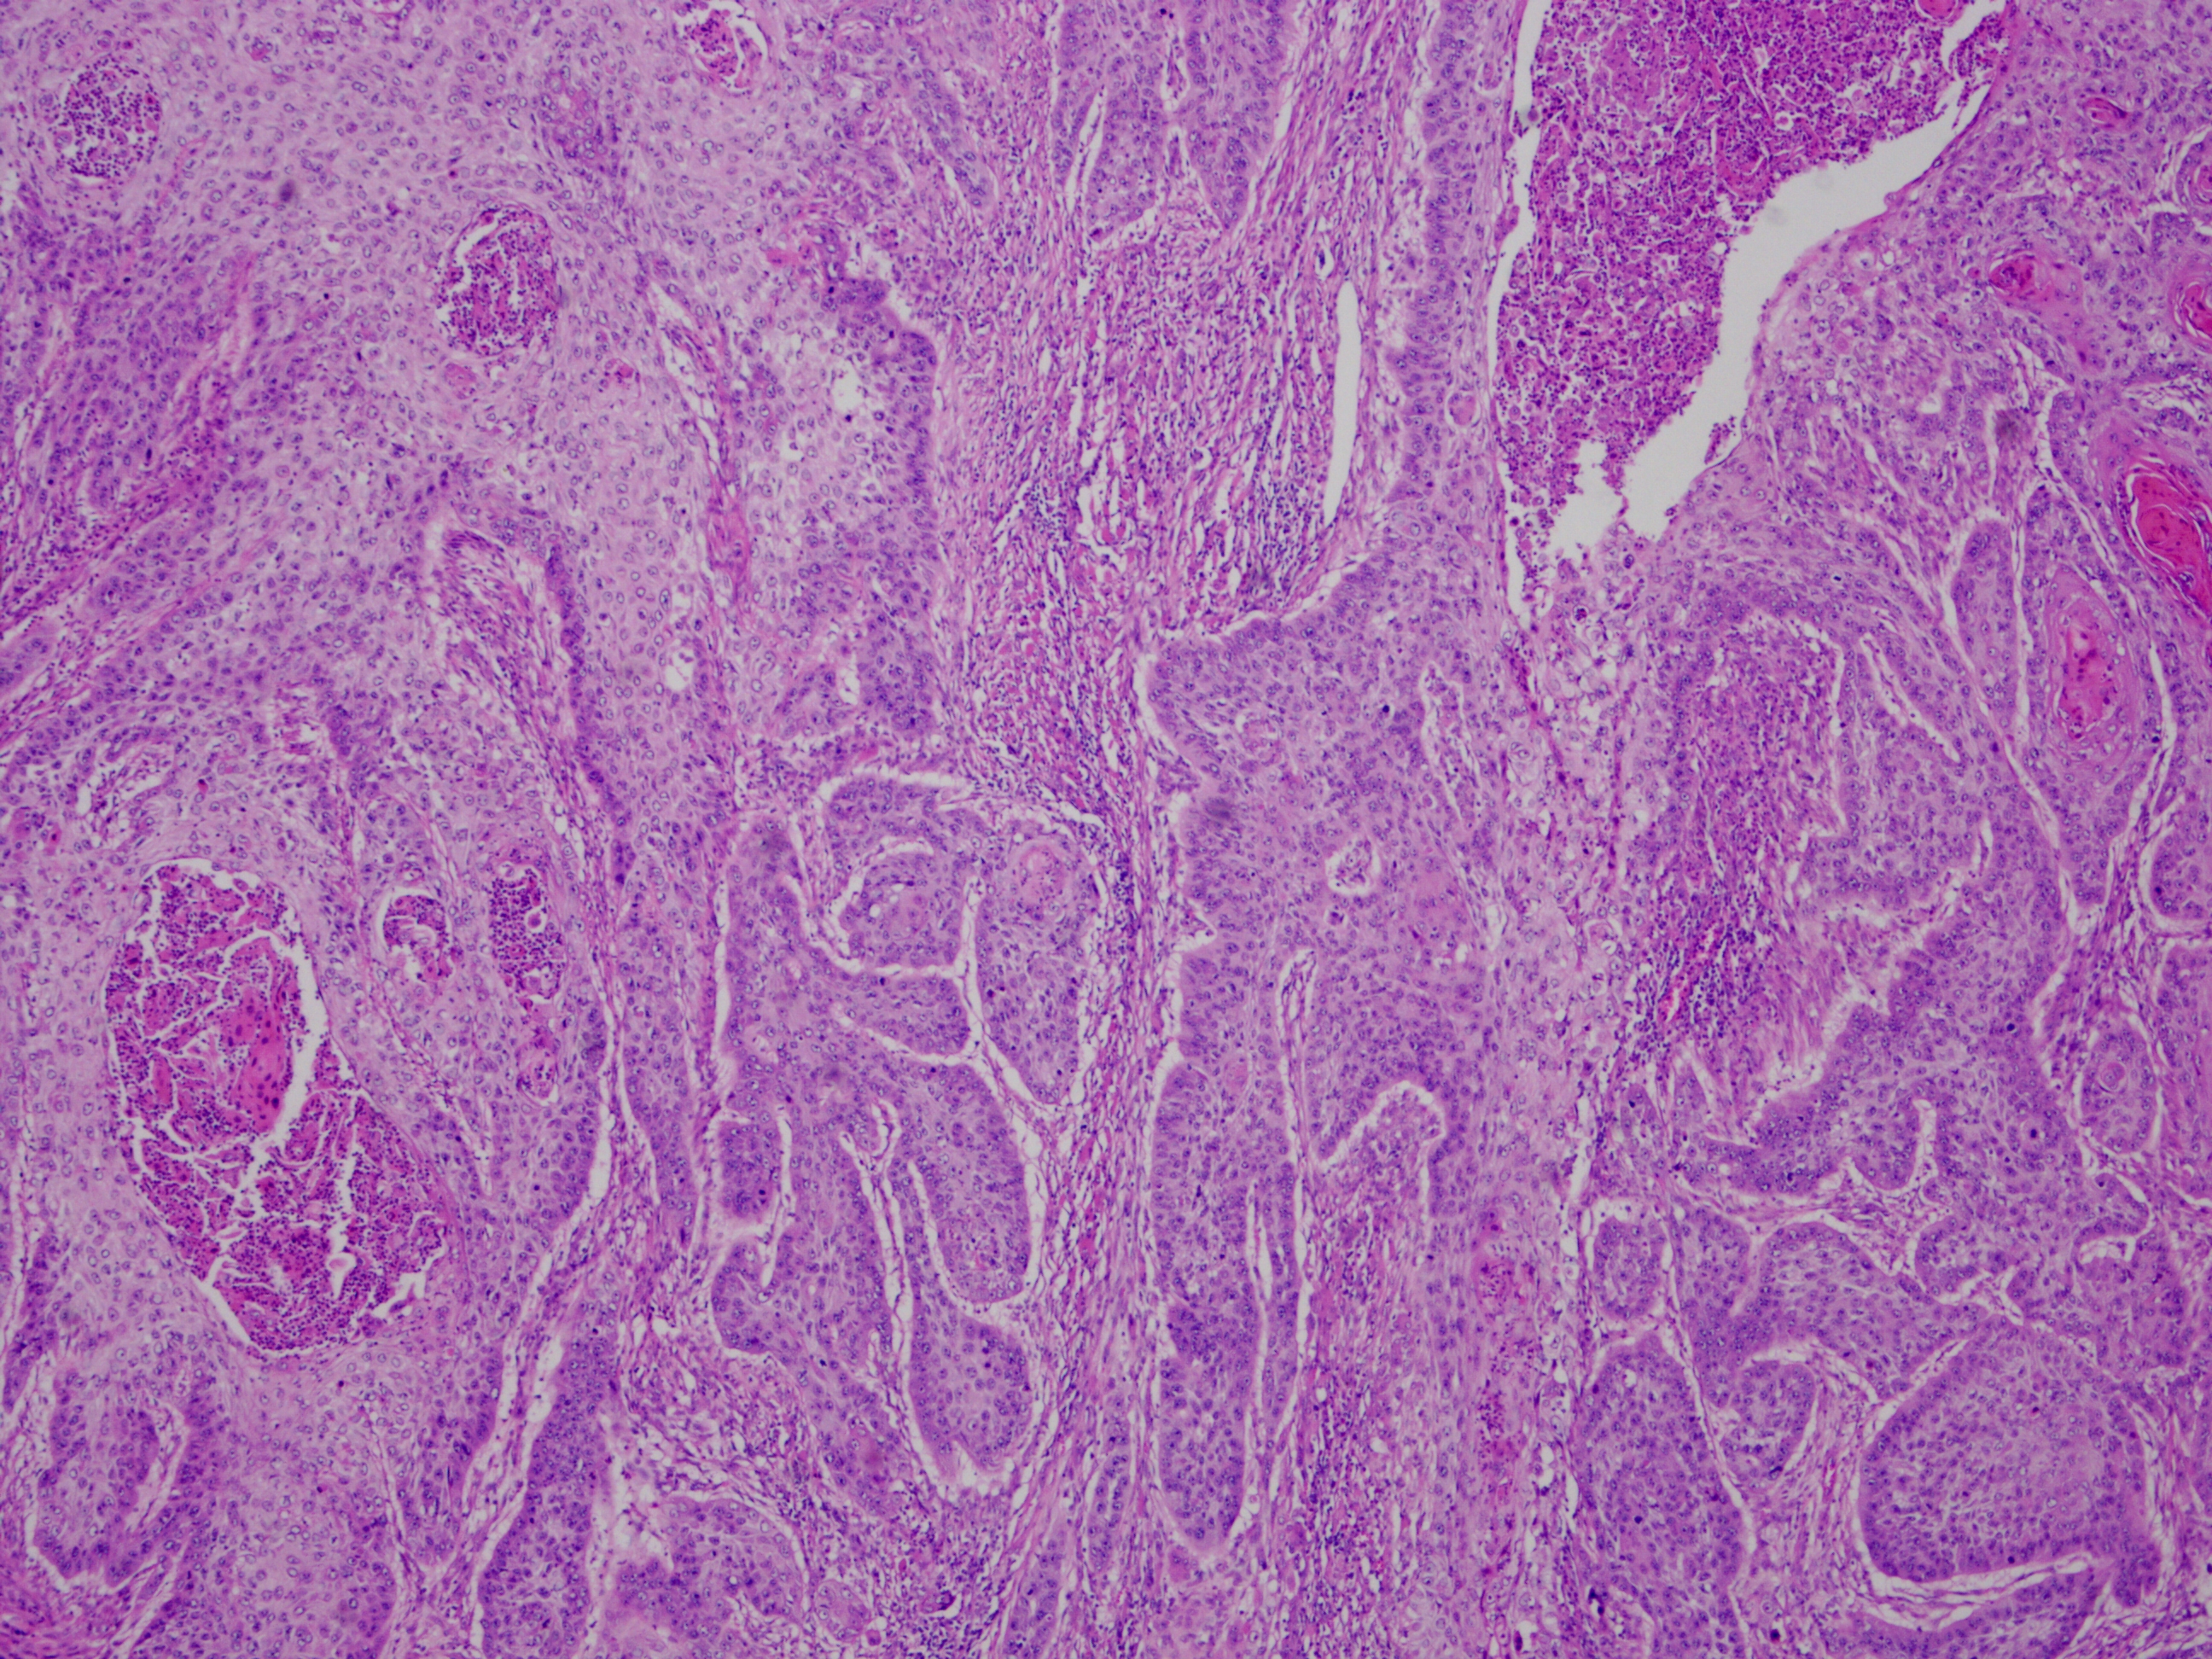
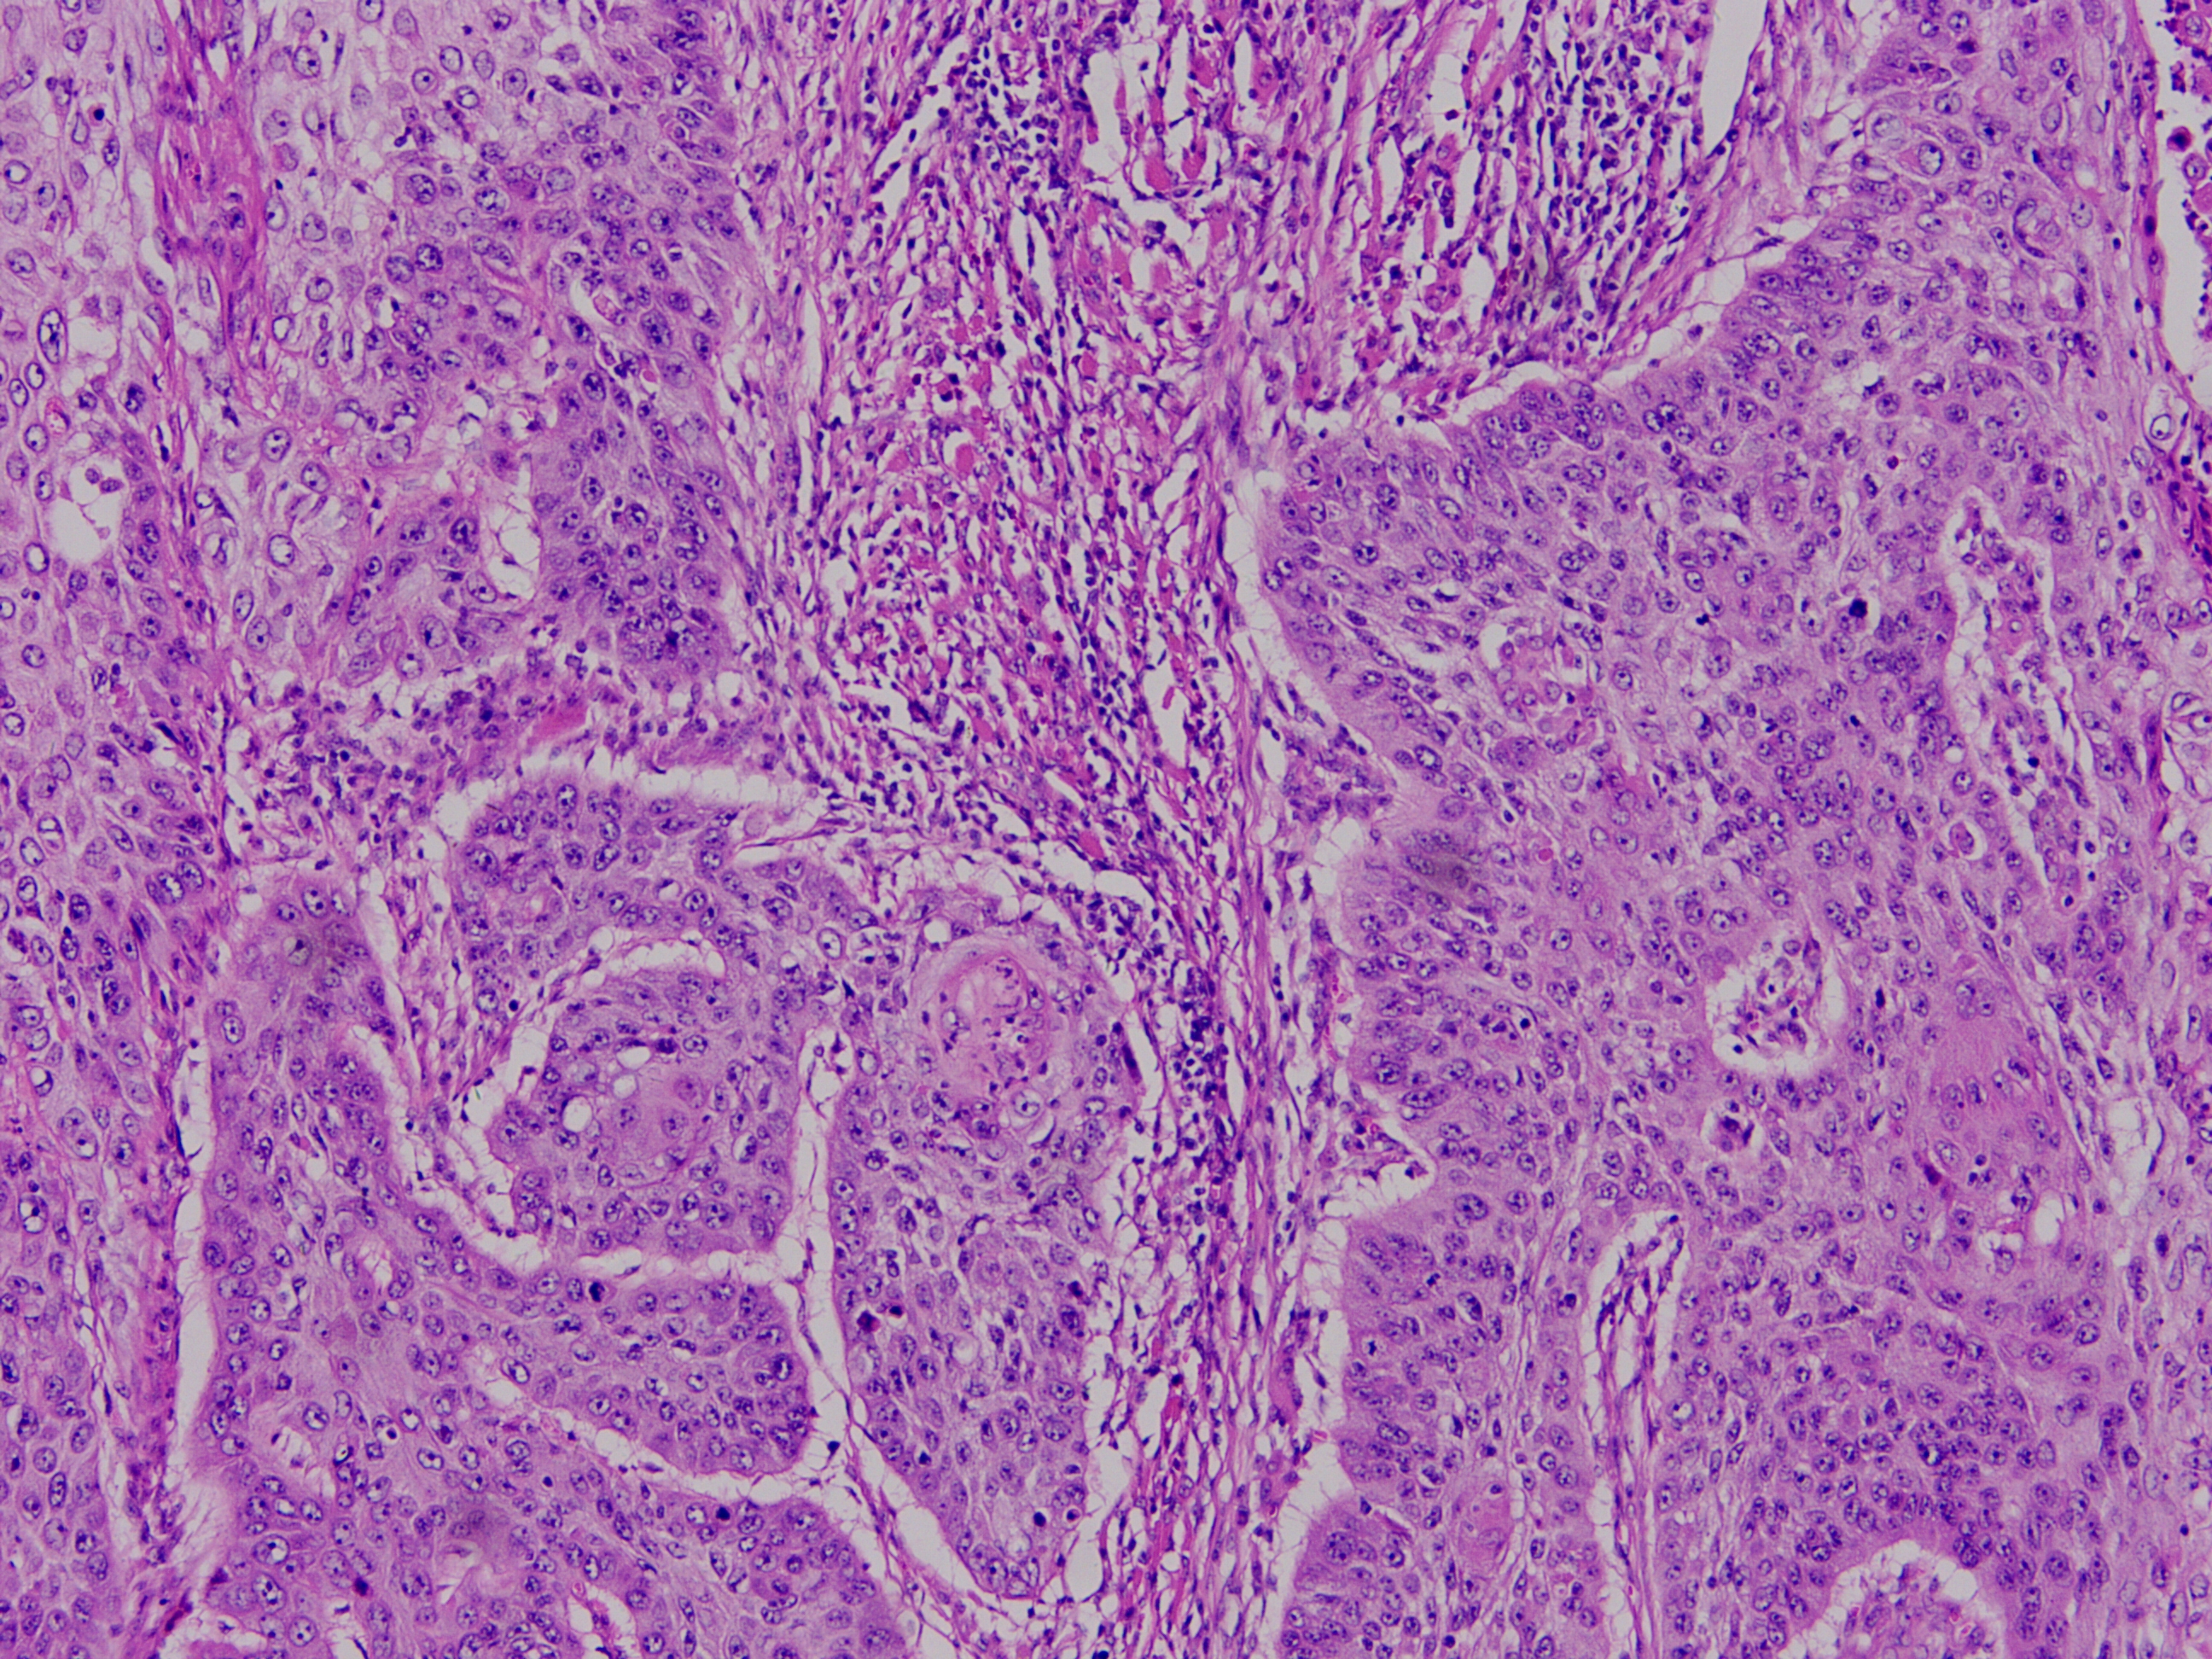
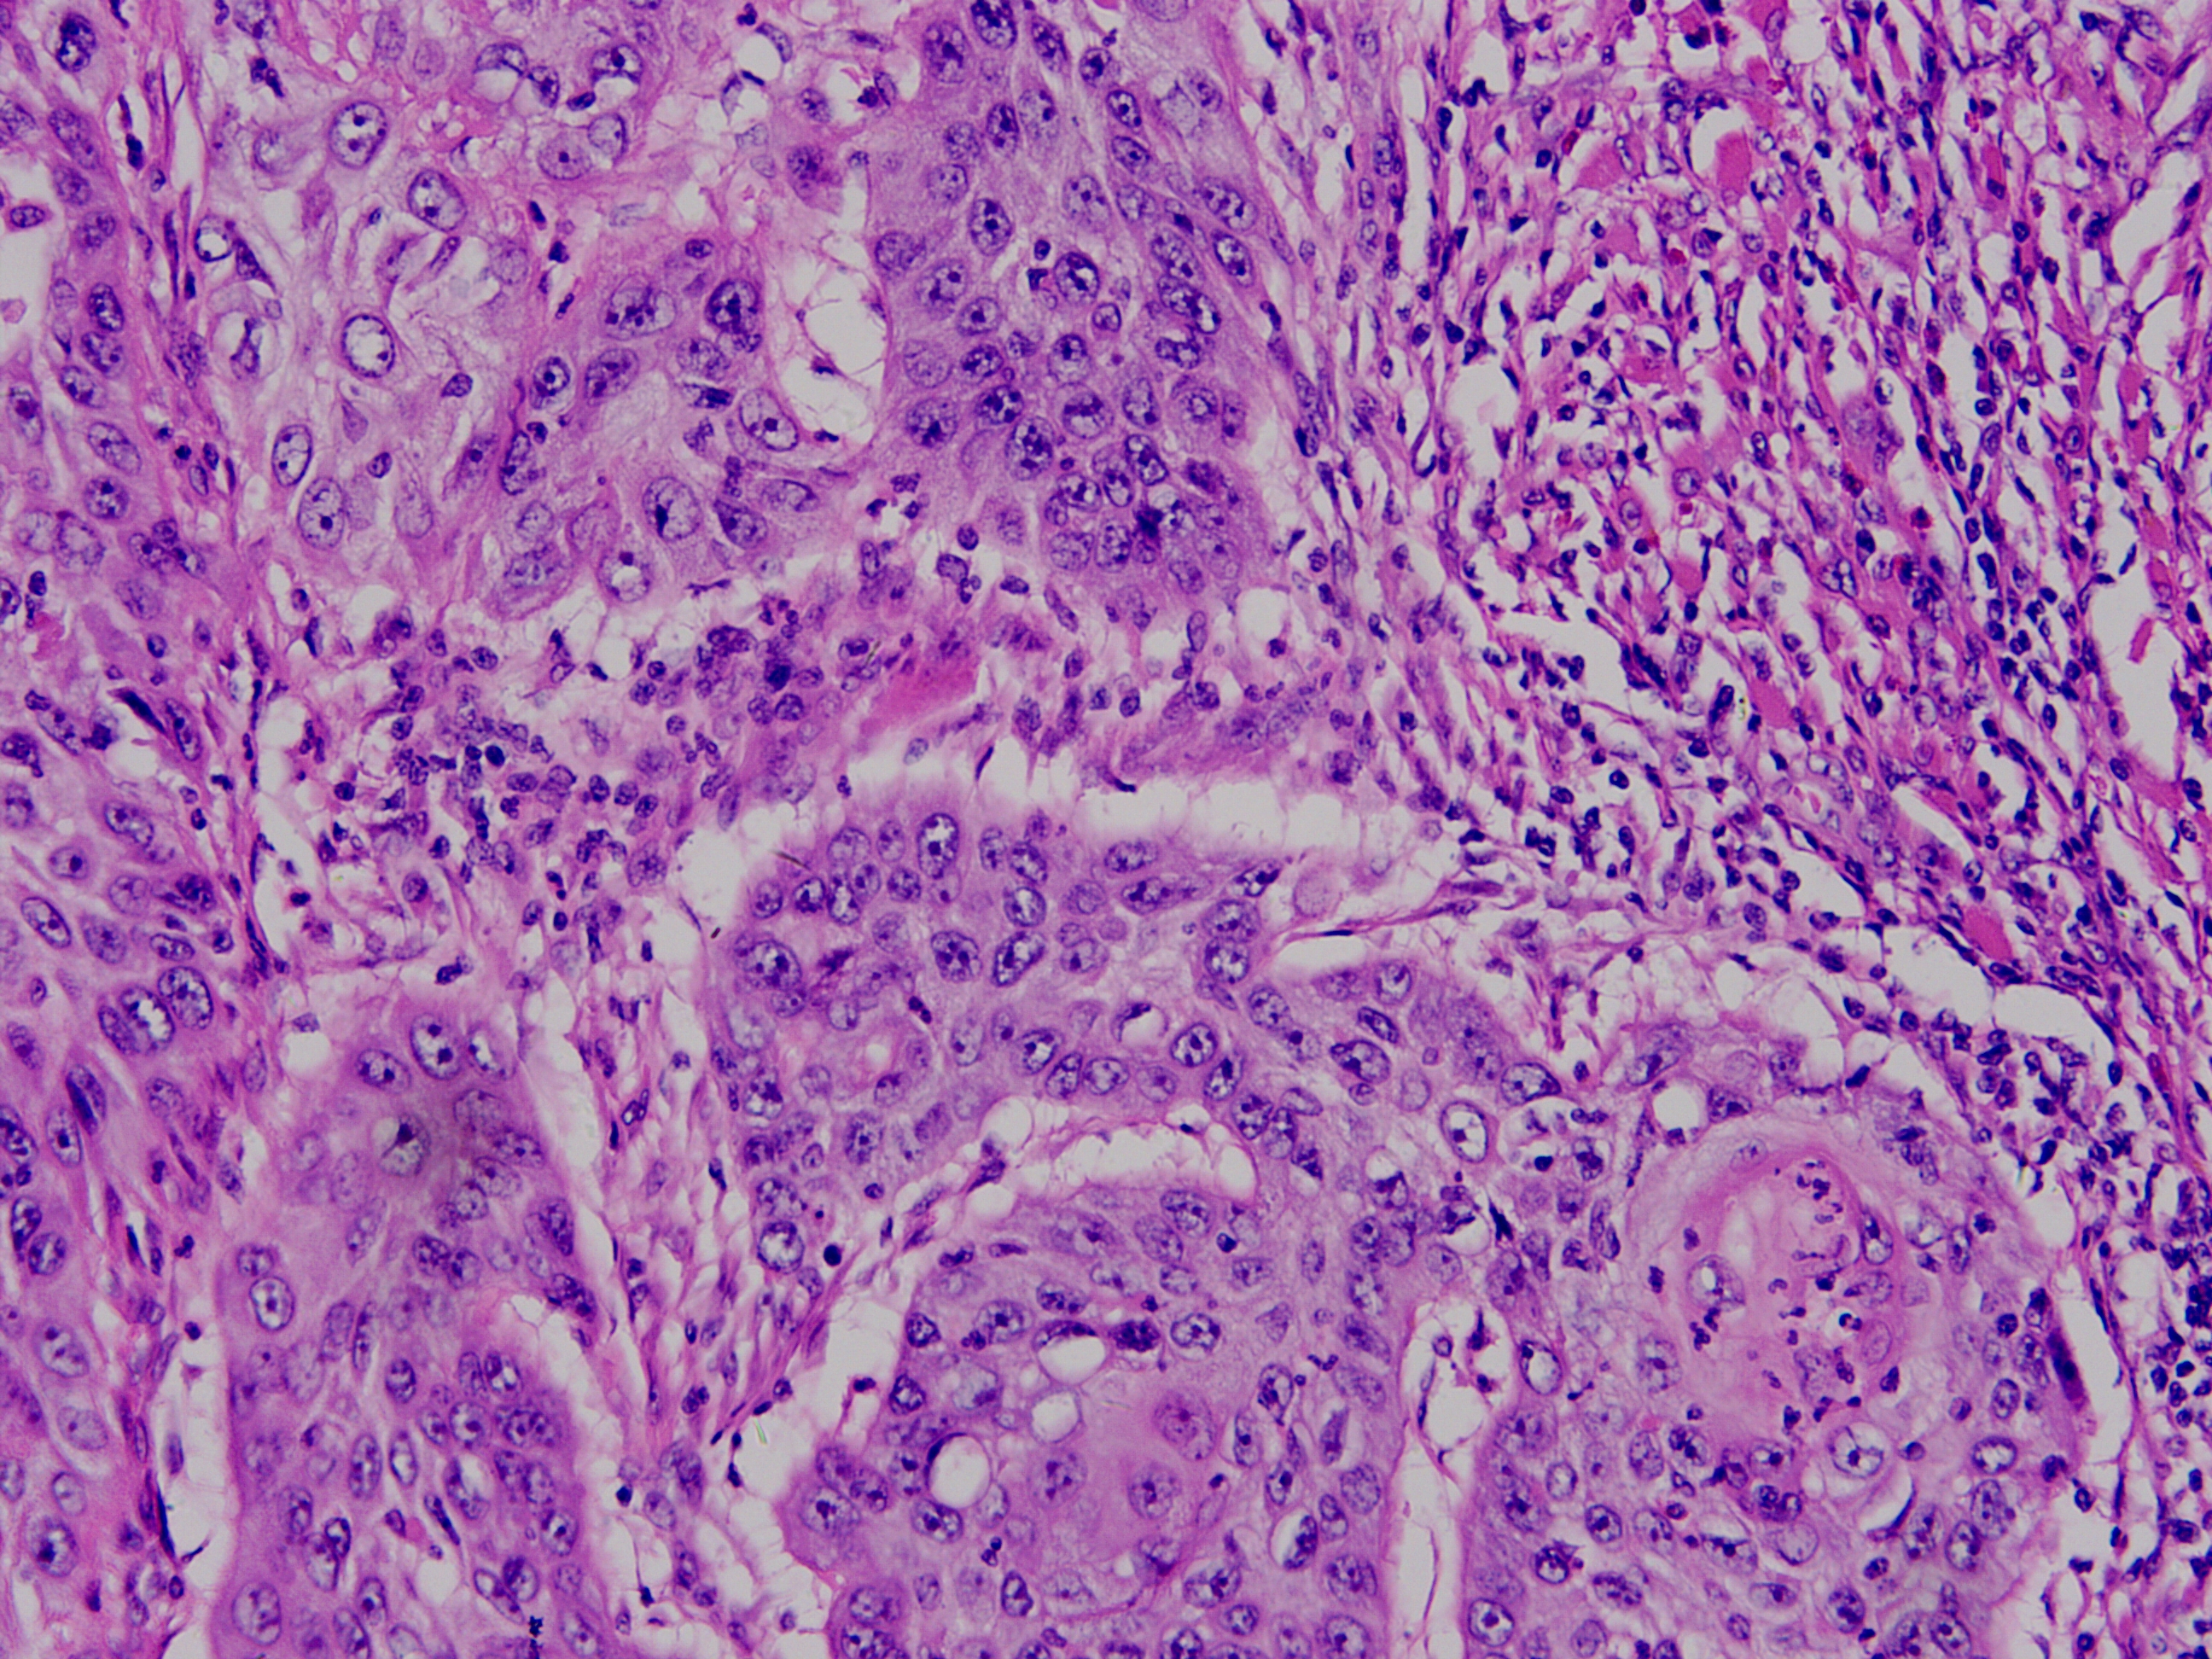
Histology of a lesion of the tongue (H&E). The pathologist photographed the core of the tumor at original magnifications of x40, x100 and x200, in that order.
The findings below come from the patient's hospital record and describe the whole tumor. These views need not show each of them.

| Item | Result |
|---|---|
| Diagnosis | squamous cell carcinoma |
| Histologic grade | moderately differentiated |
| Vascular invasion | none recorded |
| Perineural invasion (PNI) | none recorded |
| Lymph node metastasis | none recorded |
| Surgical margin | negative |